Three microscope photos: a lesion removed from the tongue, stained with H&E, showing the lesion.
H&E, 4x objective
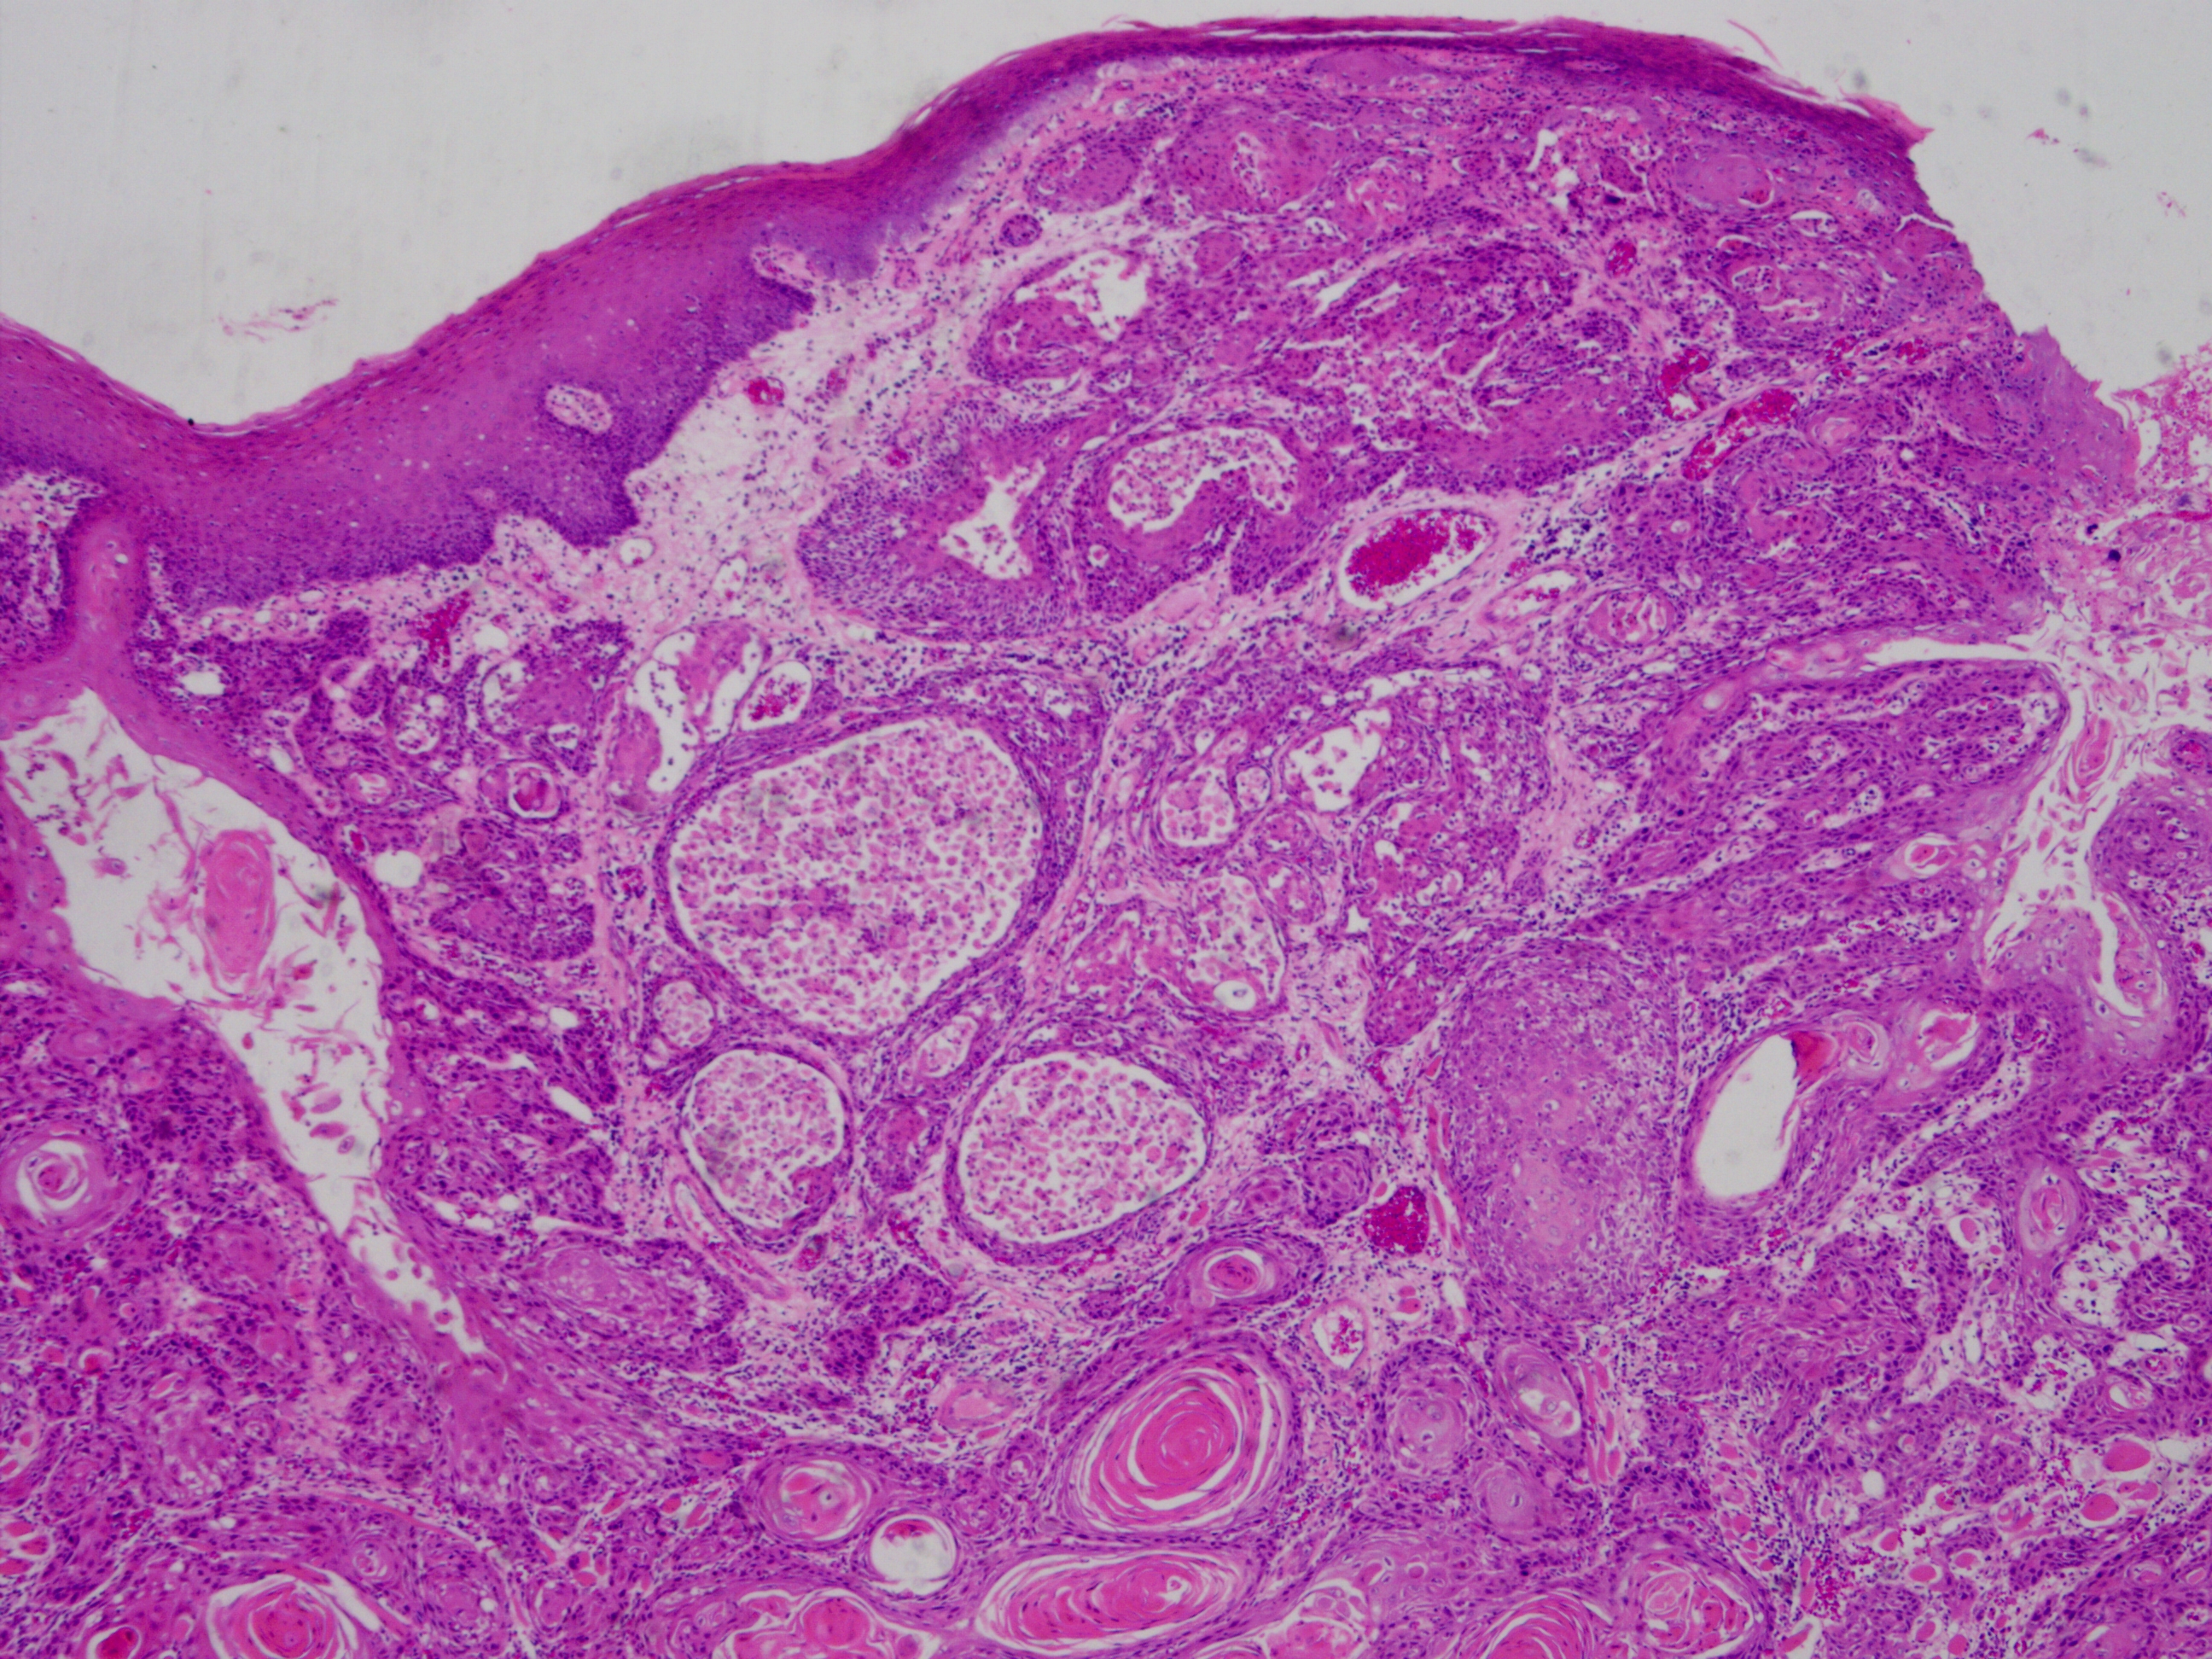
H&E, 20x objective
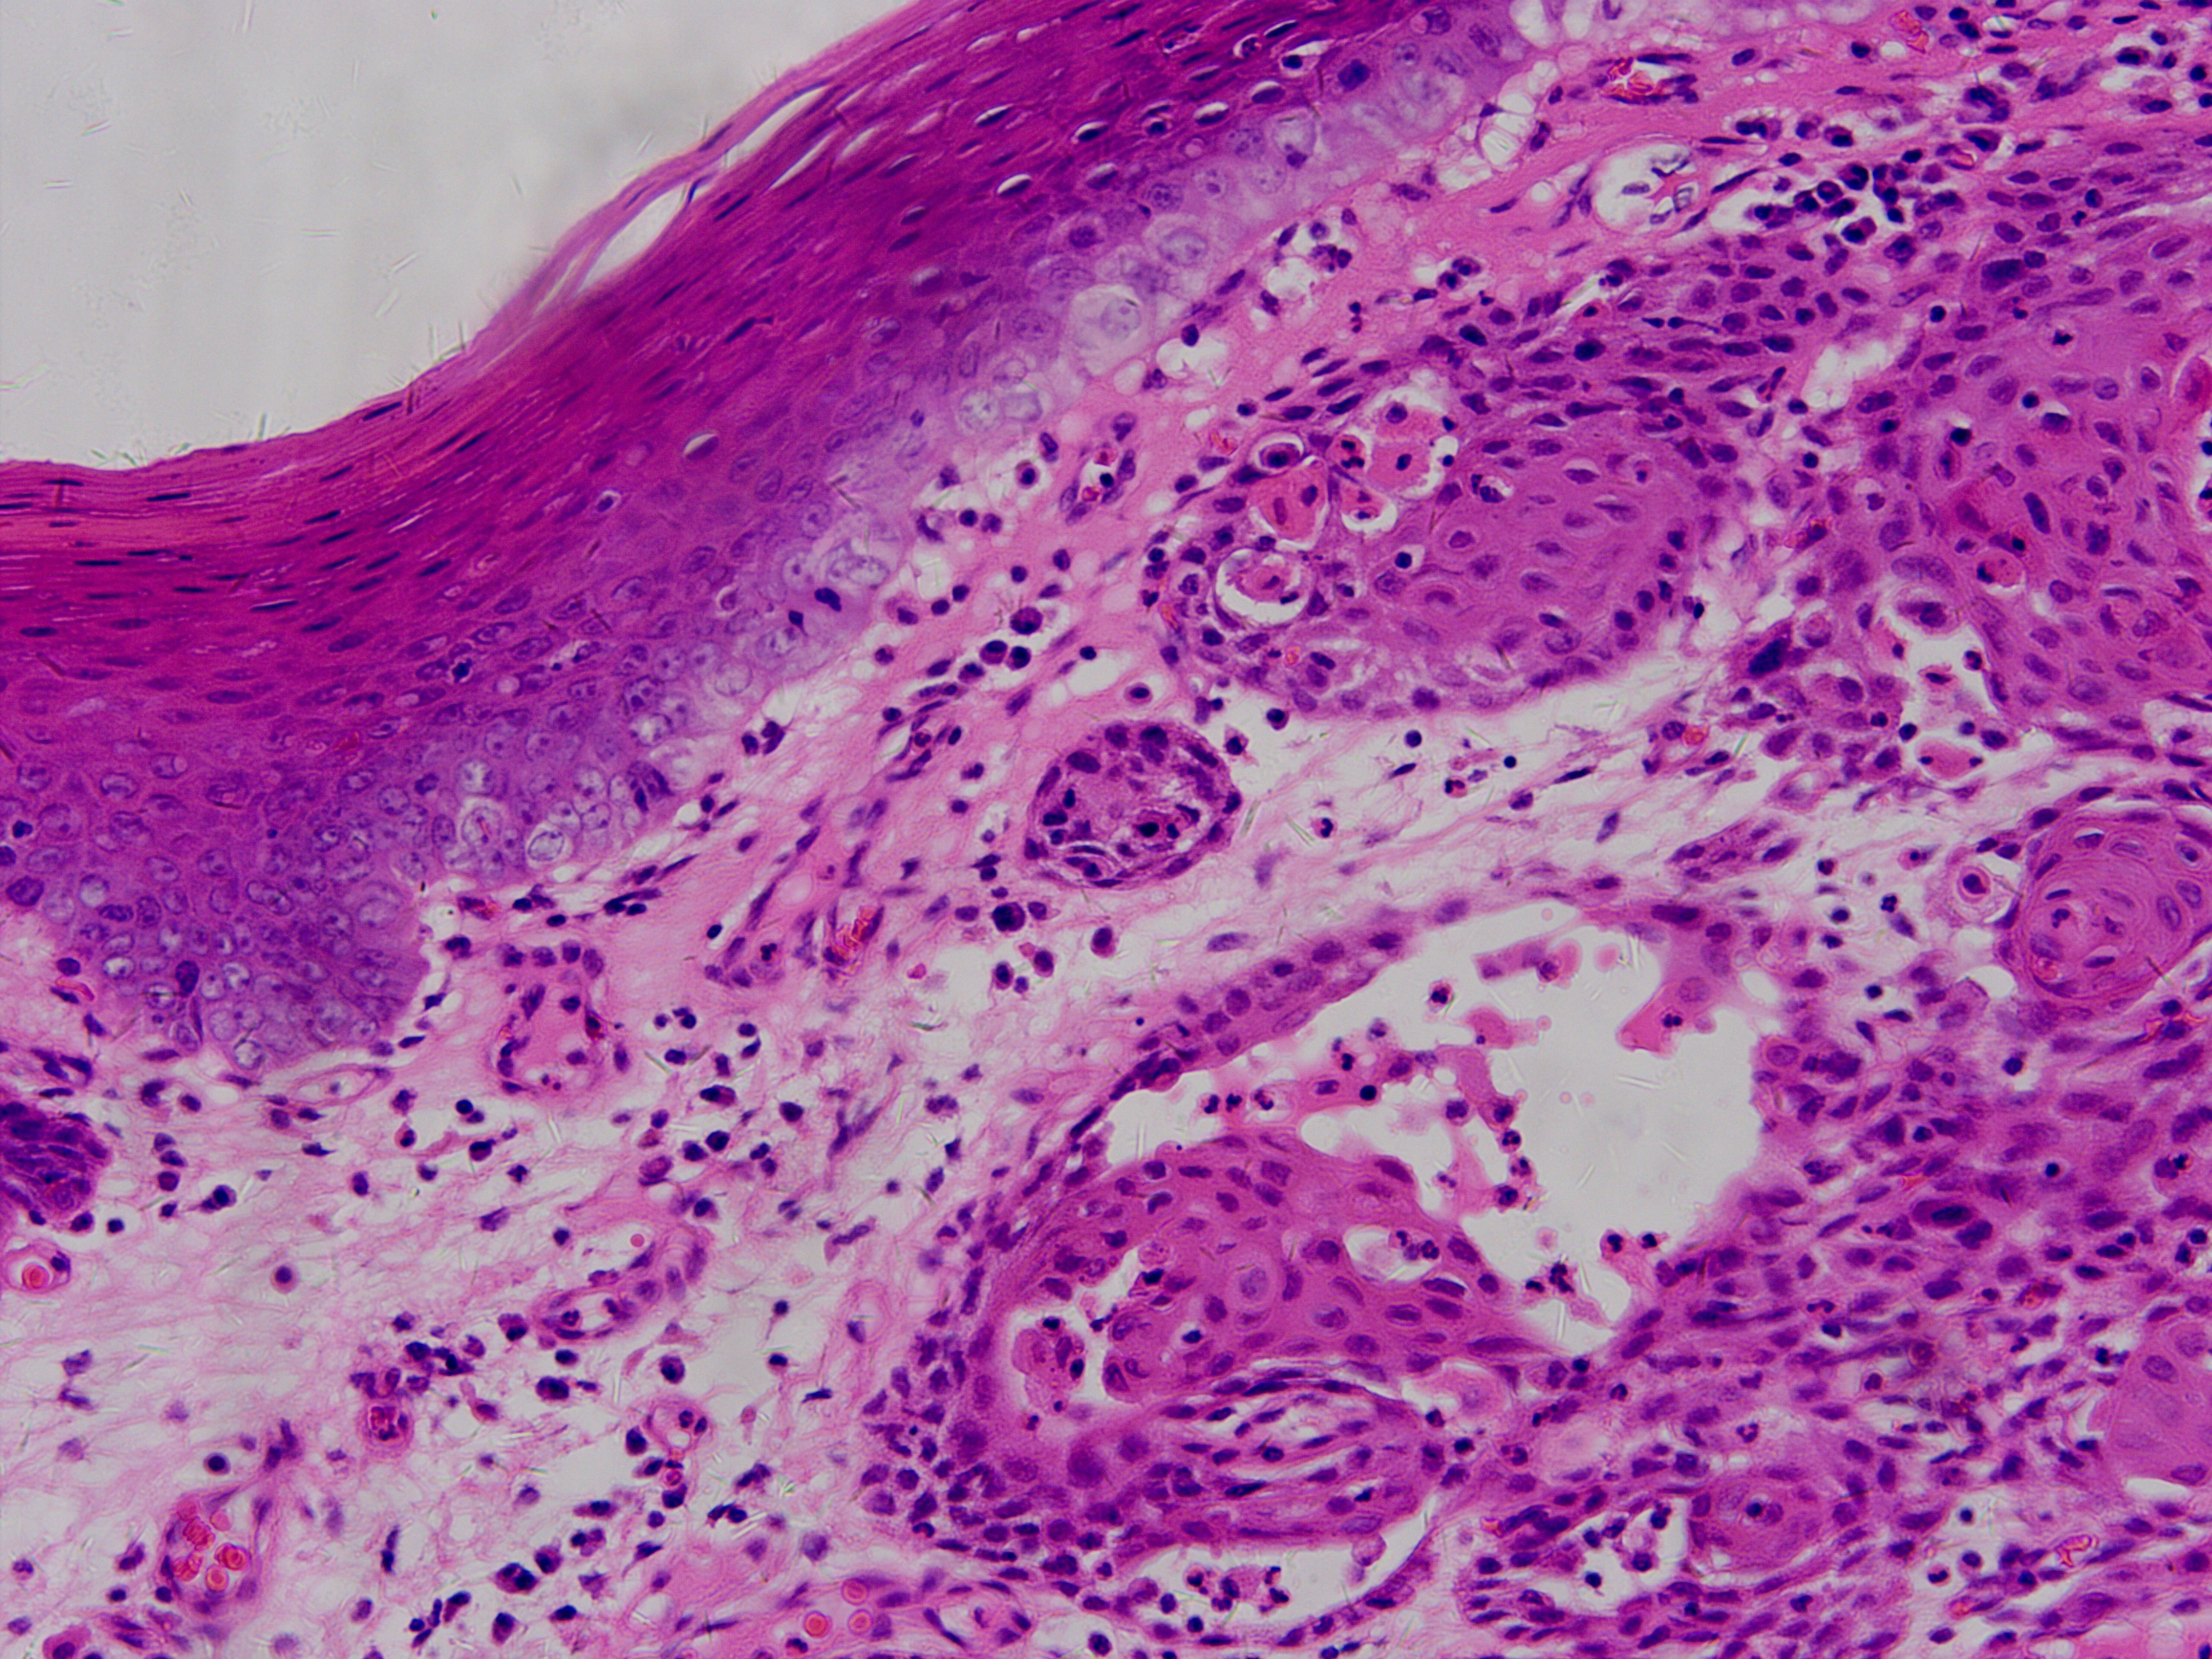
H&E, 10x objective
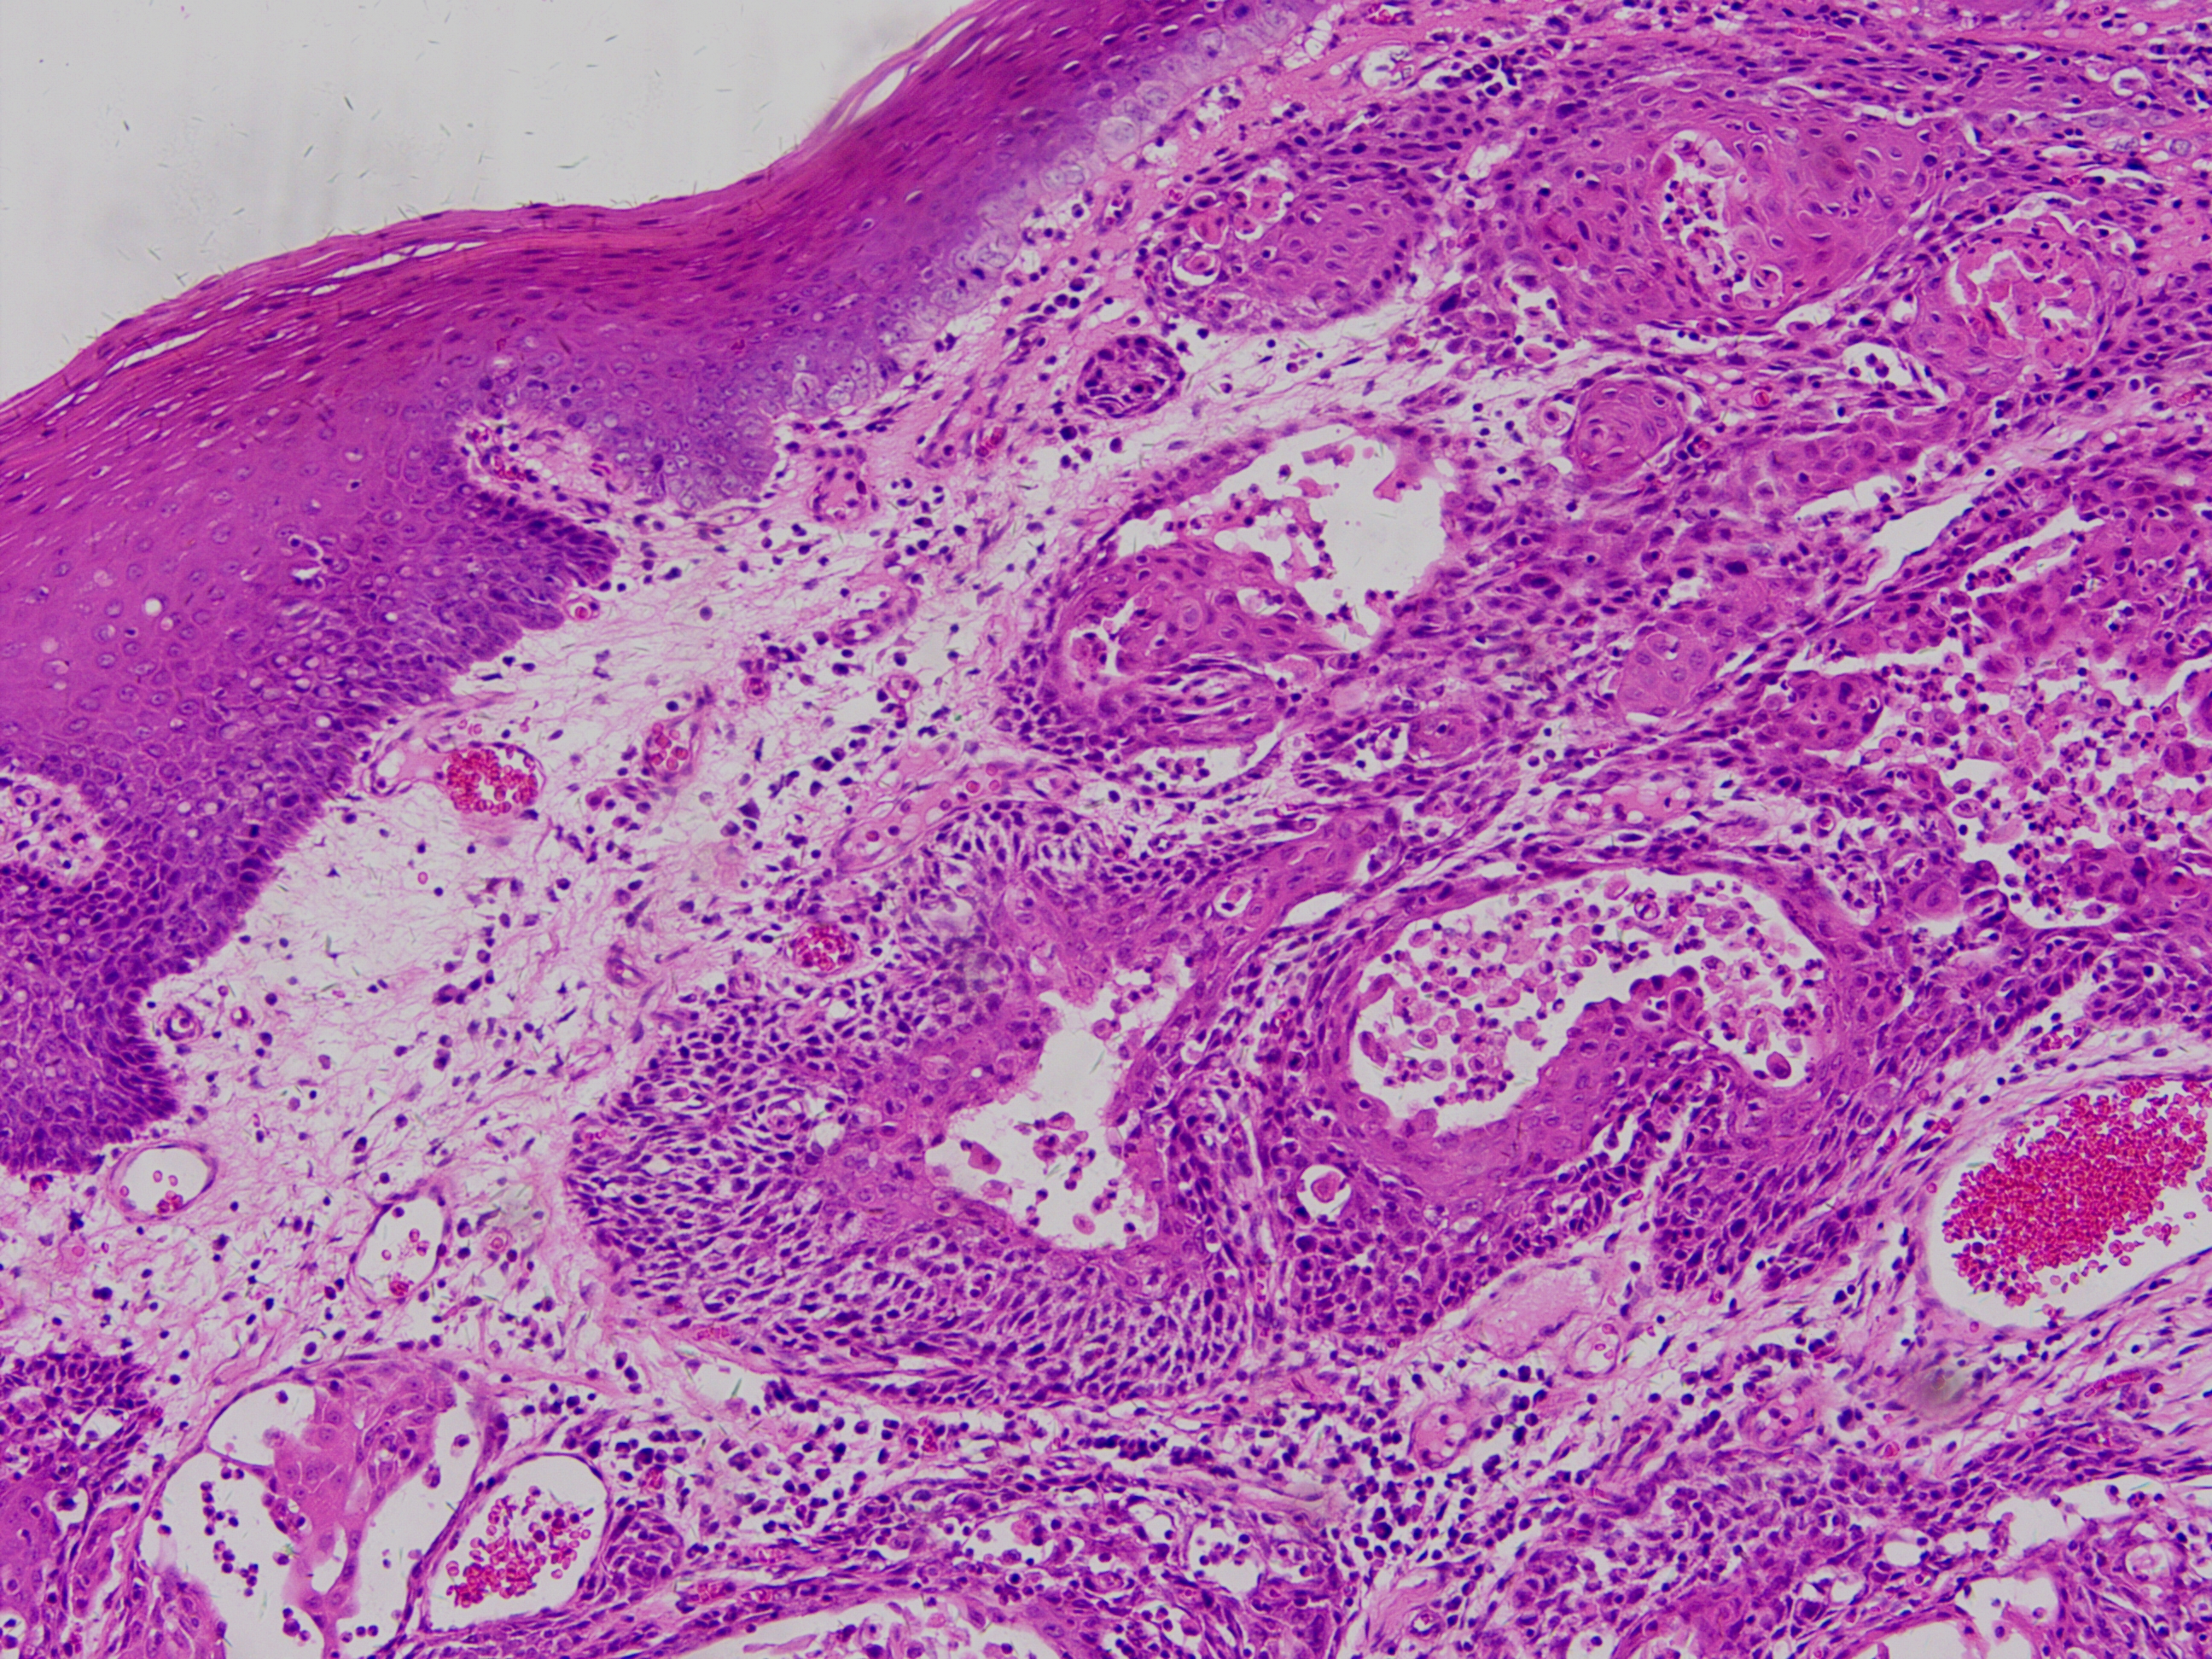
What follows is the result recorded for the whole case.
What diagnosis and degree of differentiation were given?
Well differentiated squamous cell carcinoma of the tongue.